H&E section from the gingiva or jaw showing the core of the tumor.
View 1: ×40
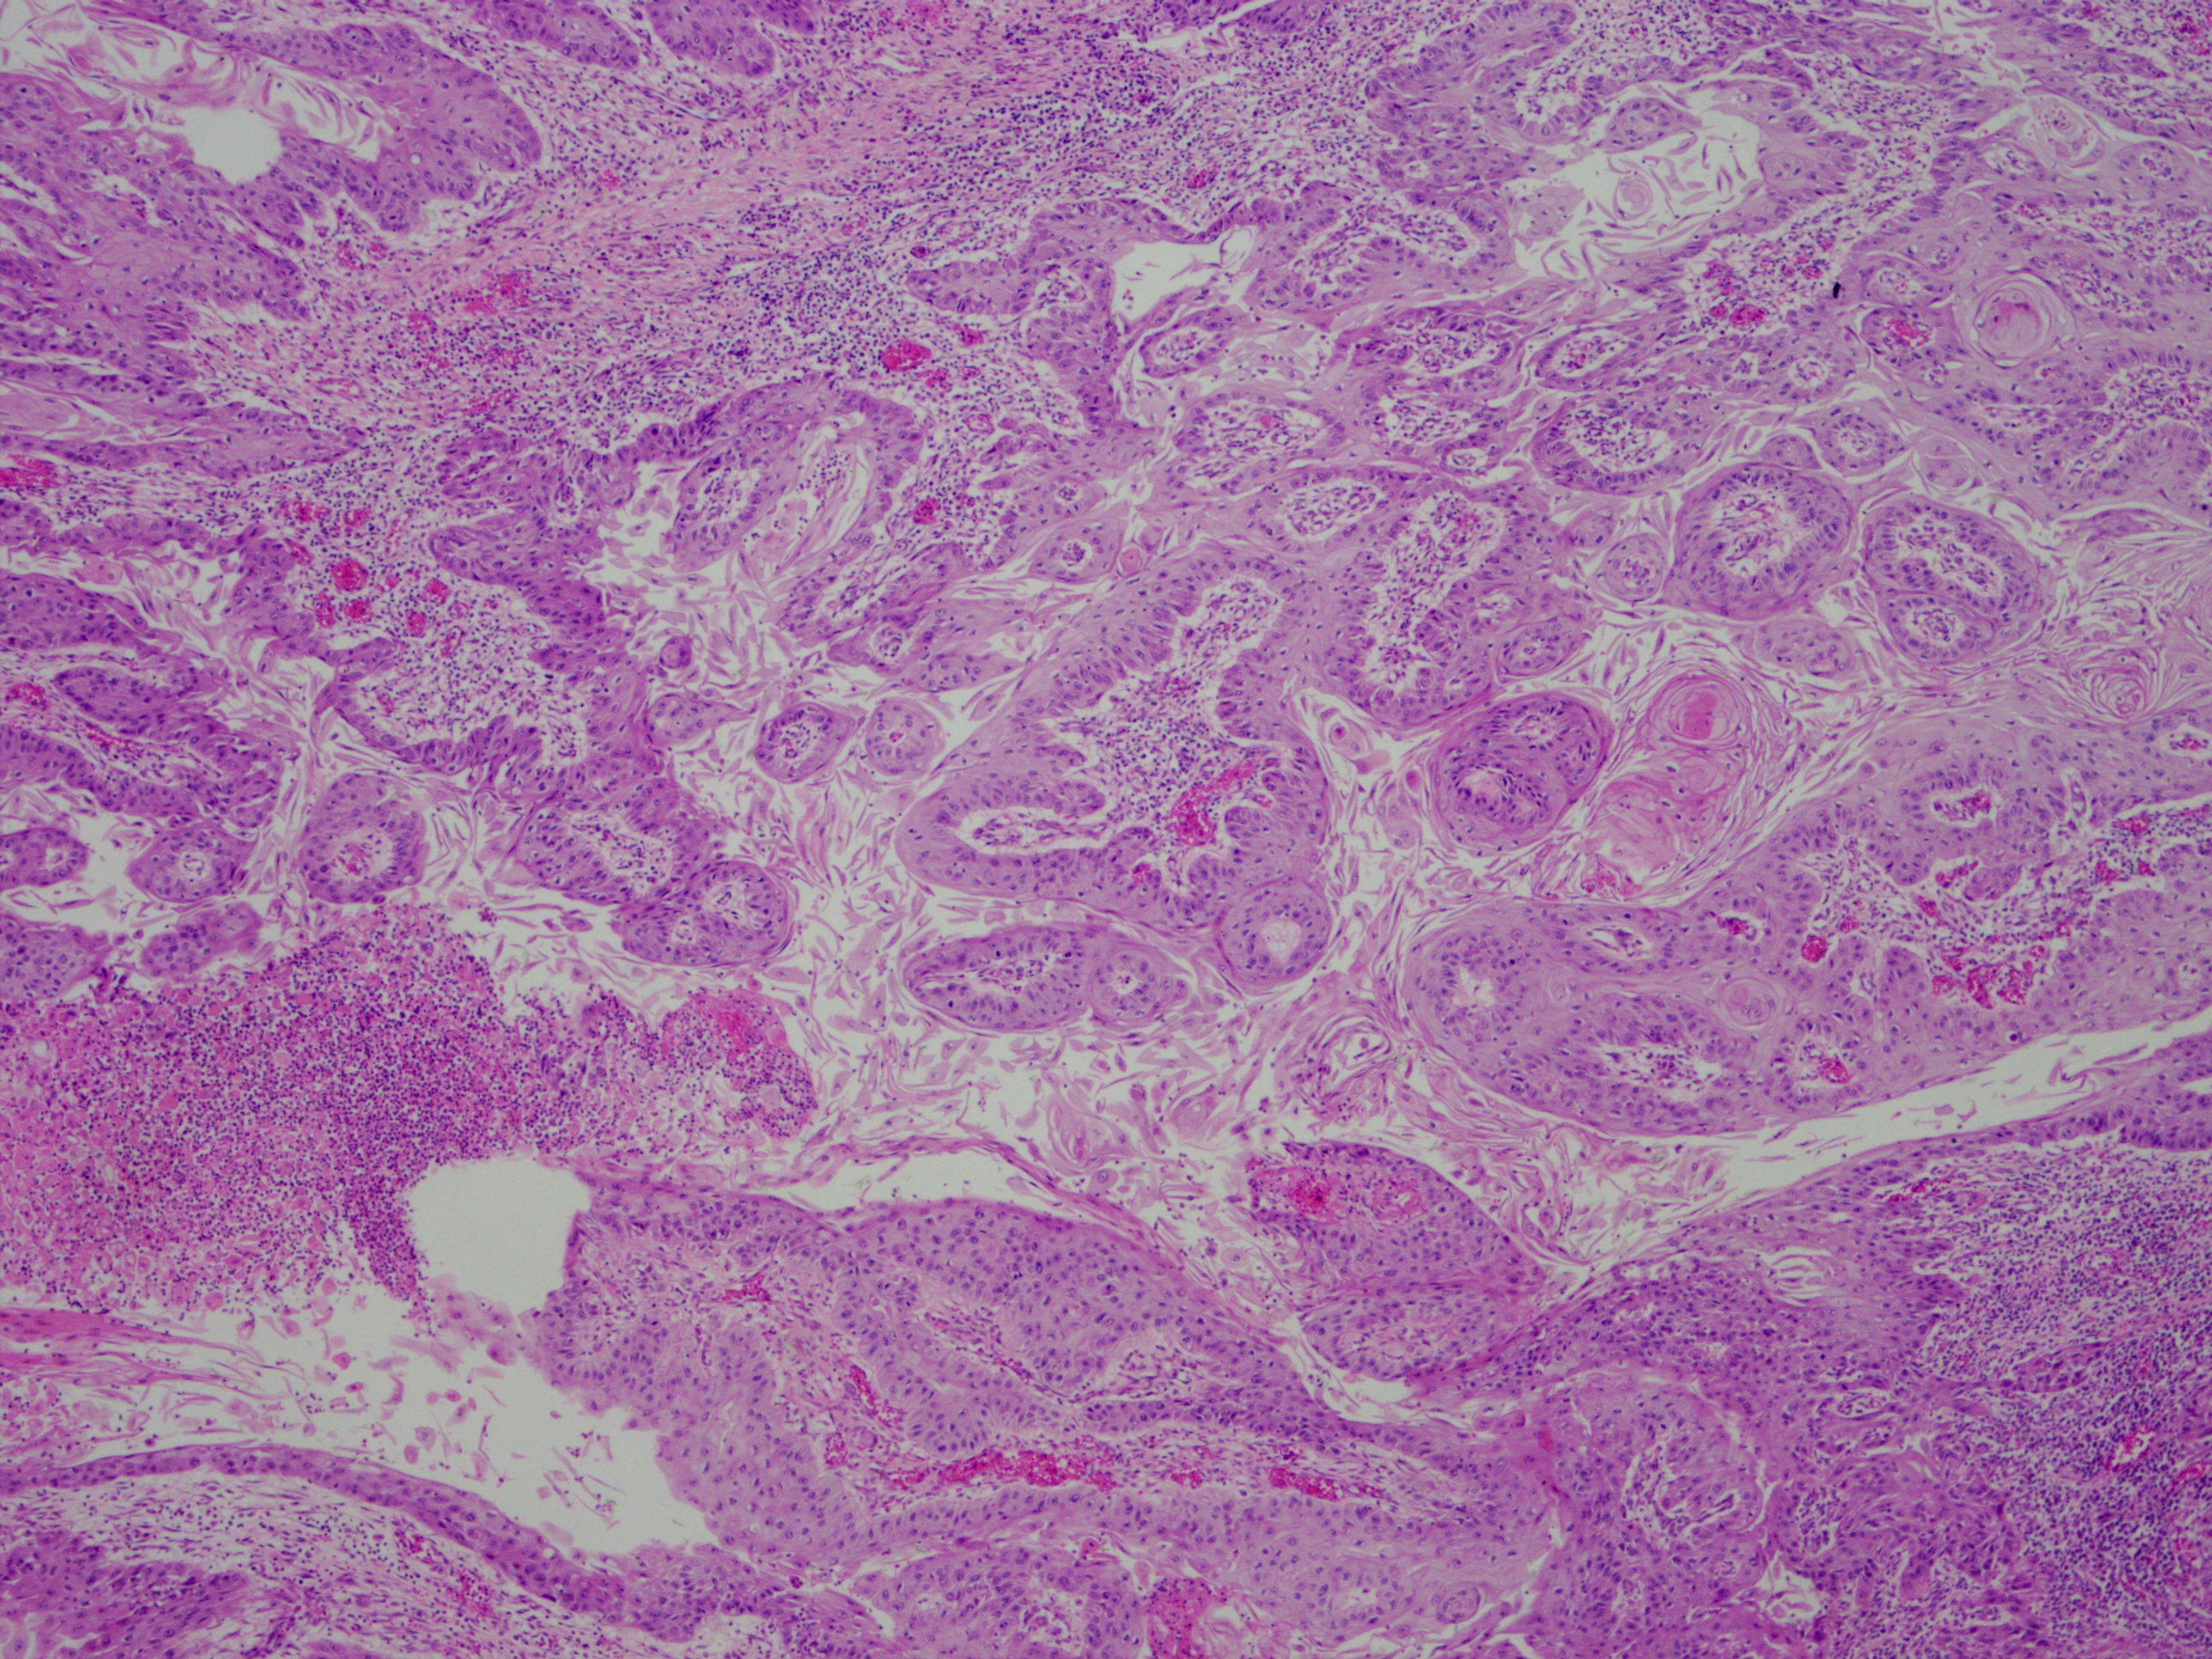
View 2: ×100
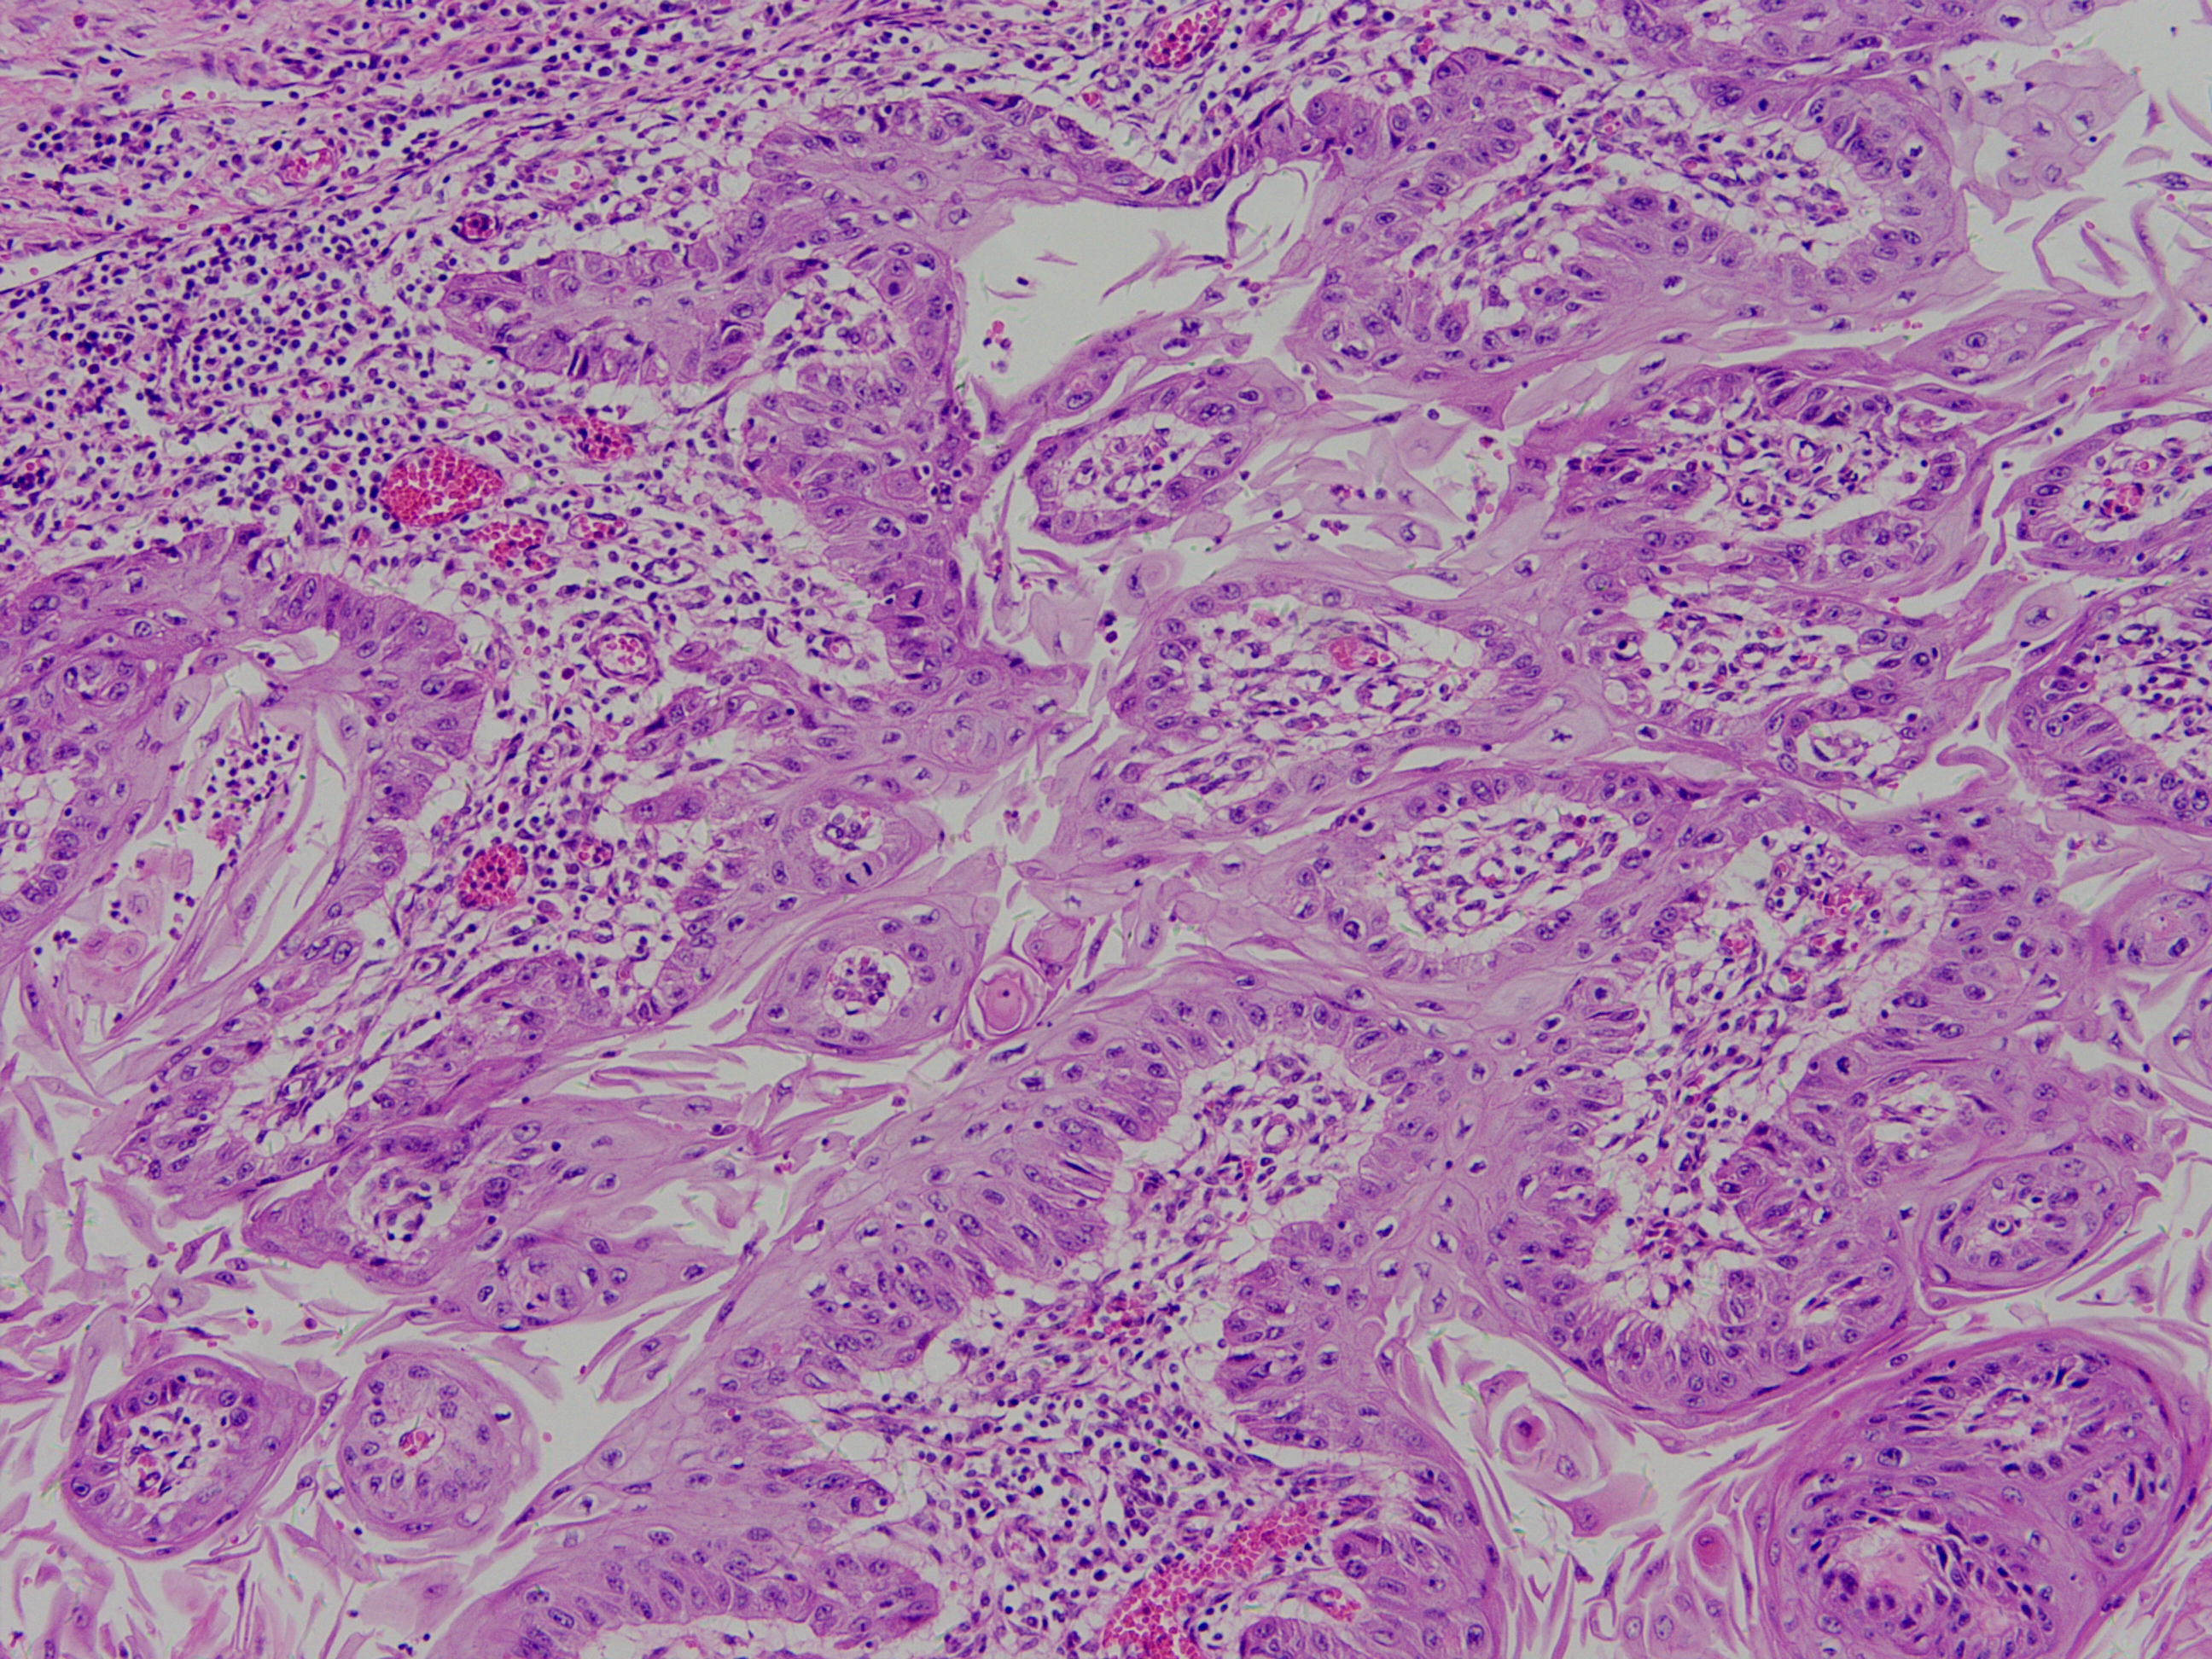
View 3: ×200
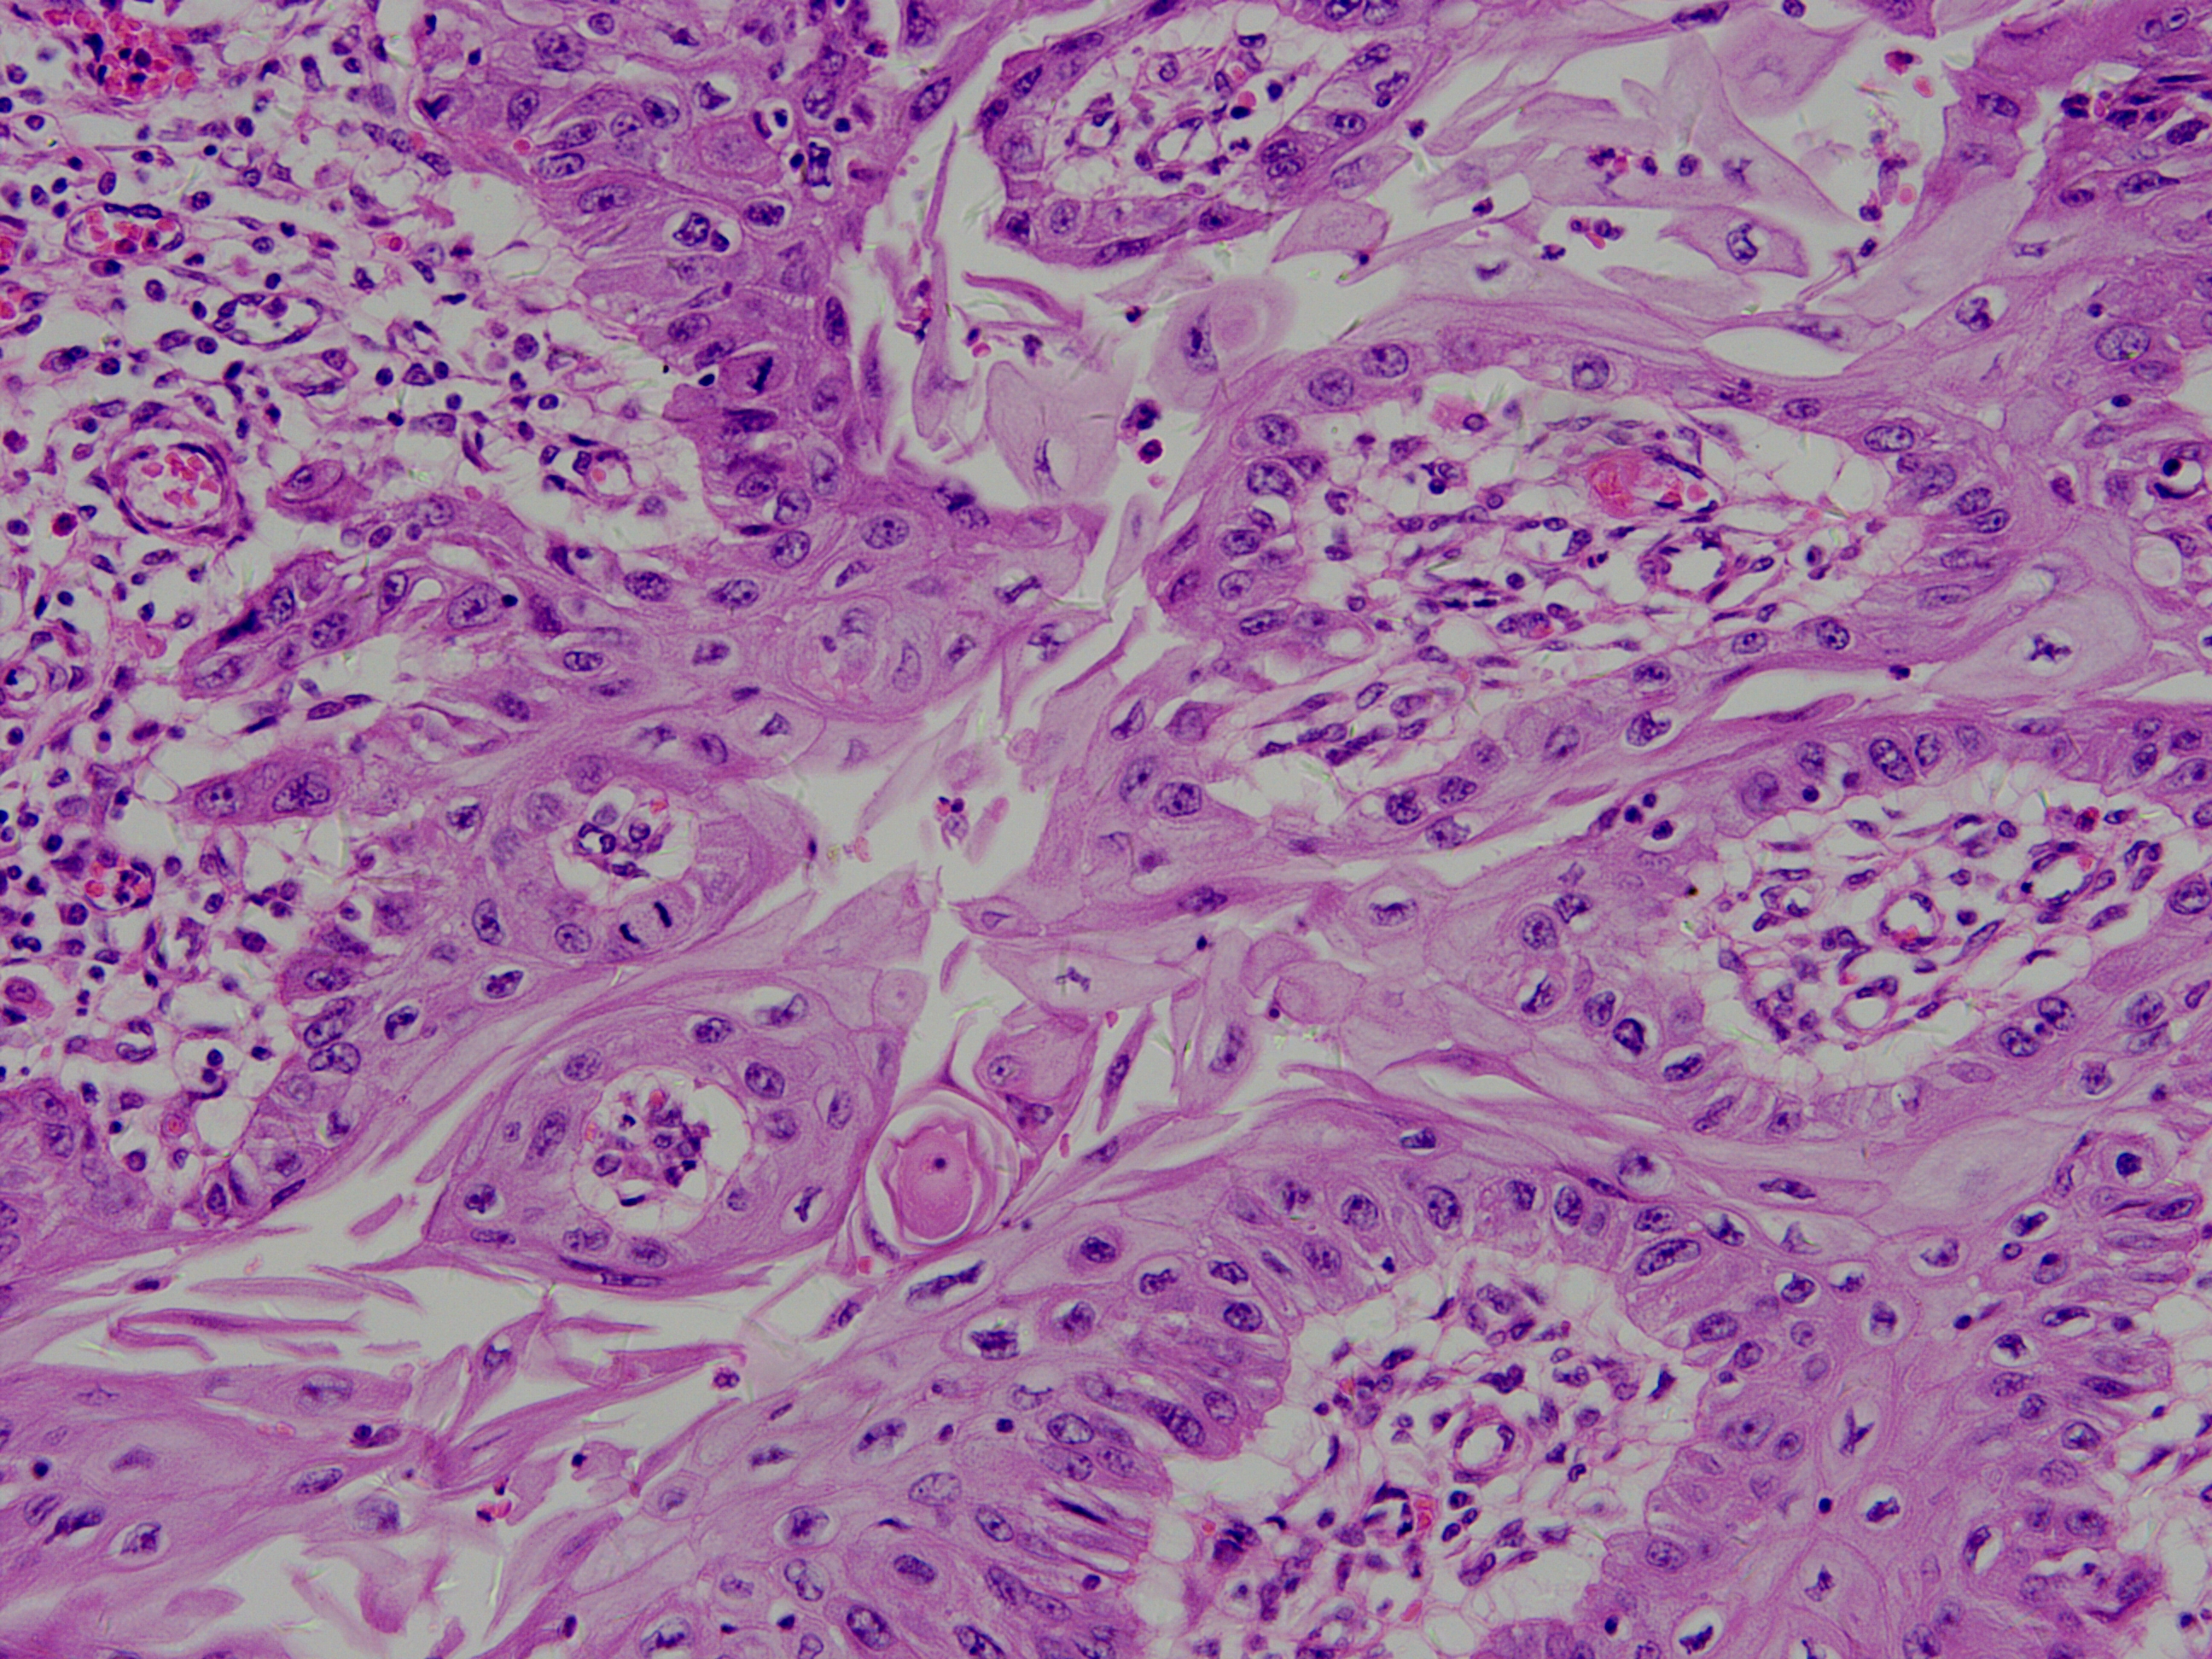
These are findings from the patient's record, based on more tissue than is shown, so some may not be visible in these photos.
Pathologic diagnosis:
Squamous cell carcinoma (SCC), well differentiated.
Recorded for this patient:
The record does not list vascular invasion, perineural invasion or lymph node metastasis. The resection margin was negative.